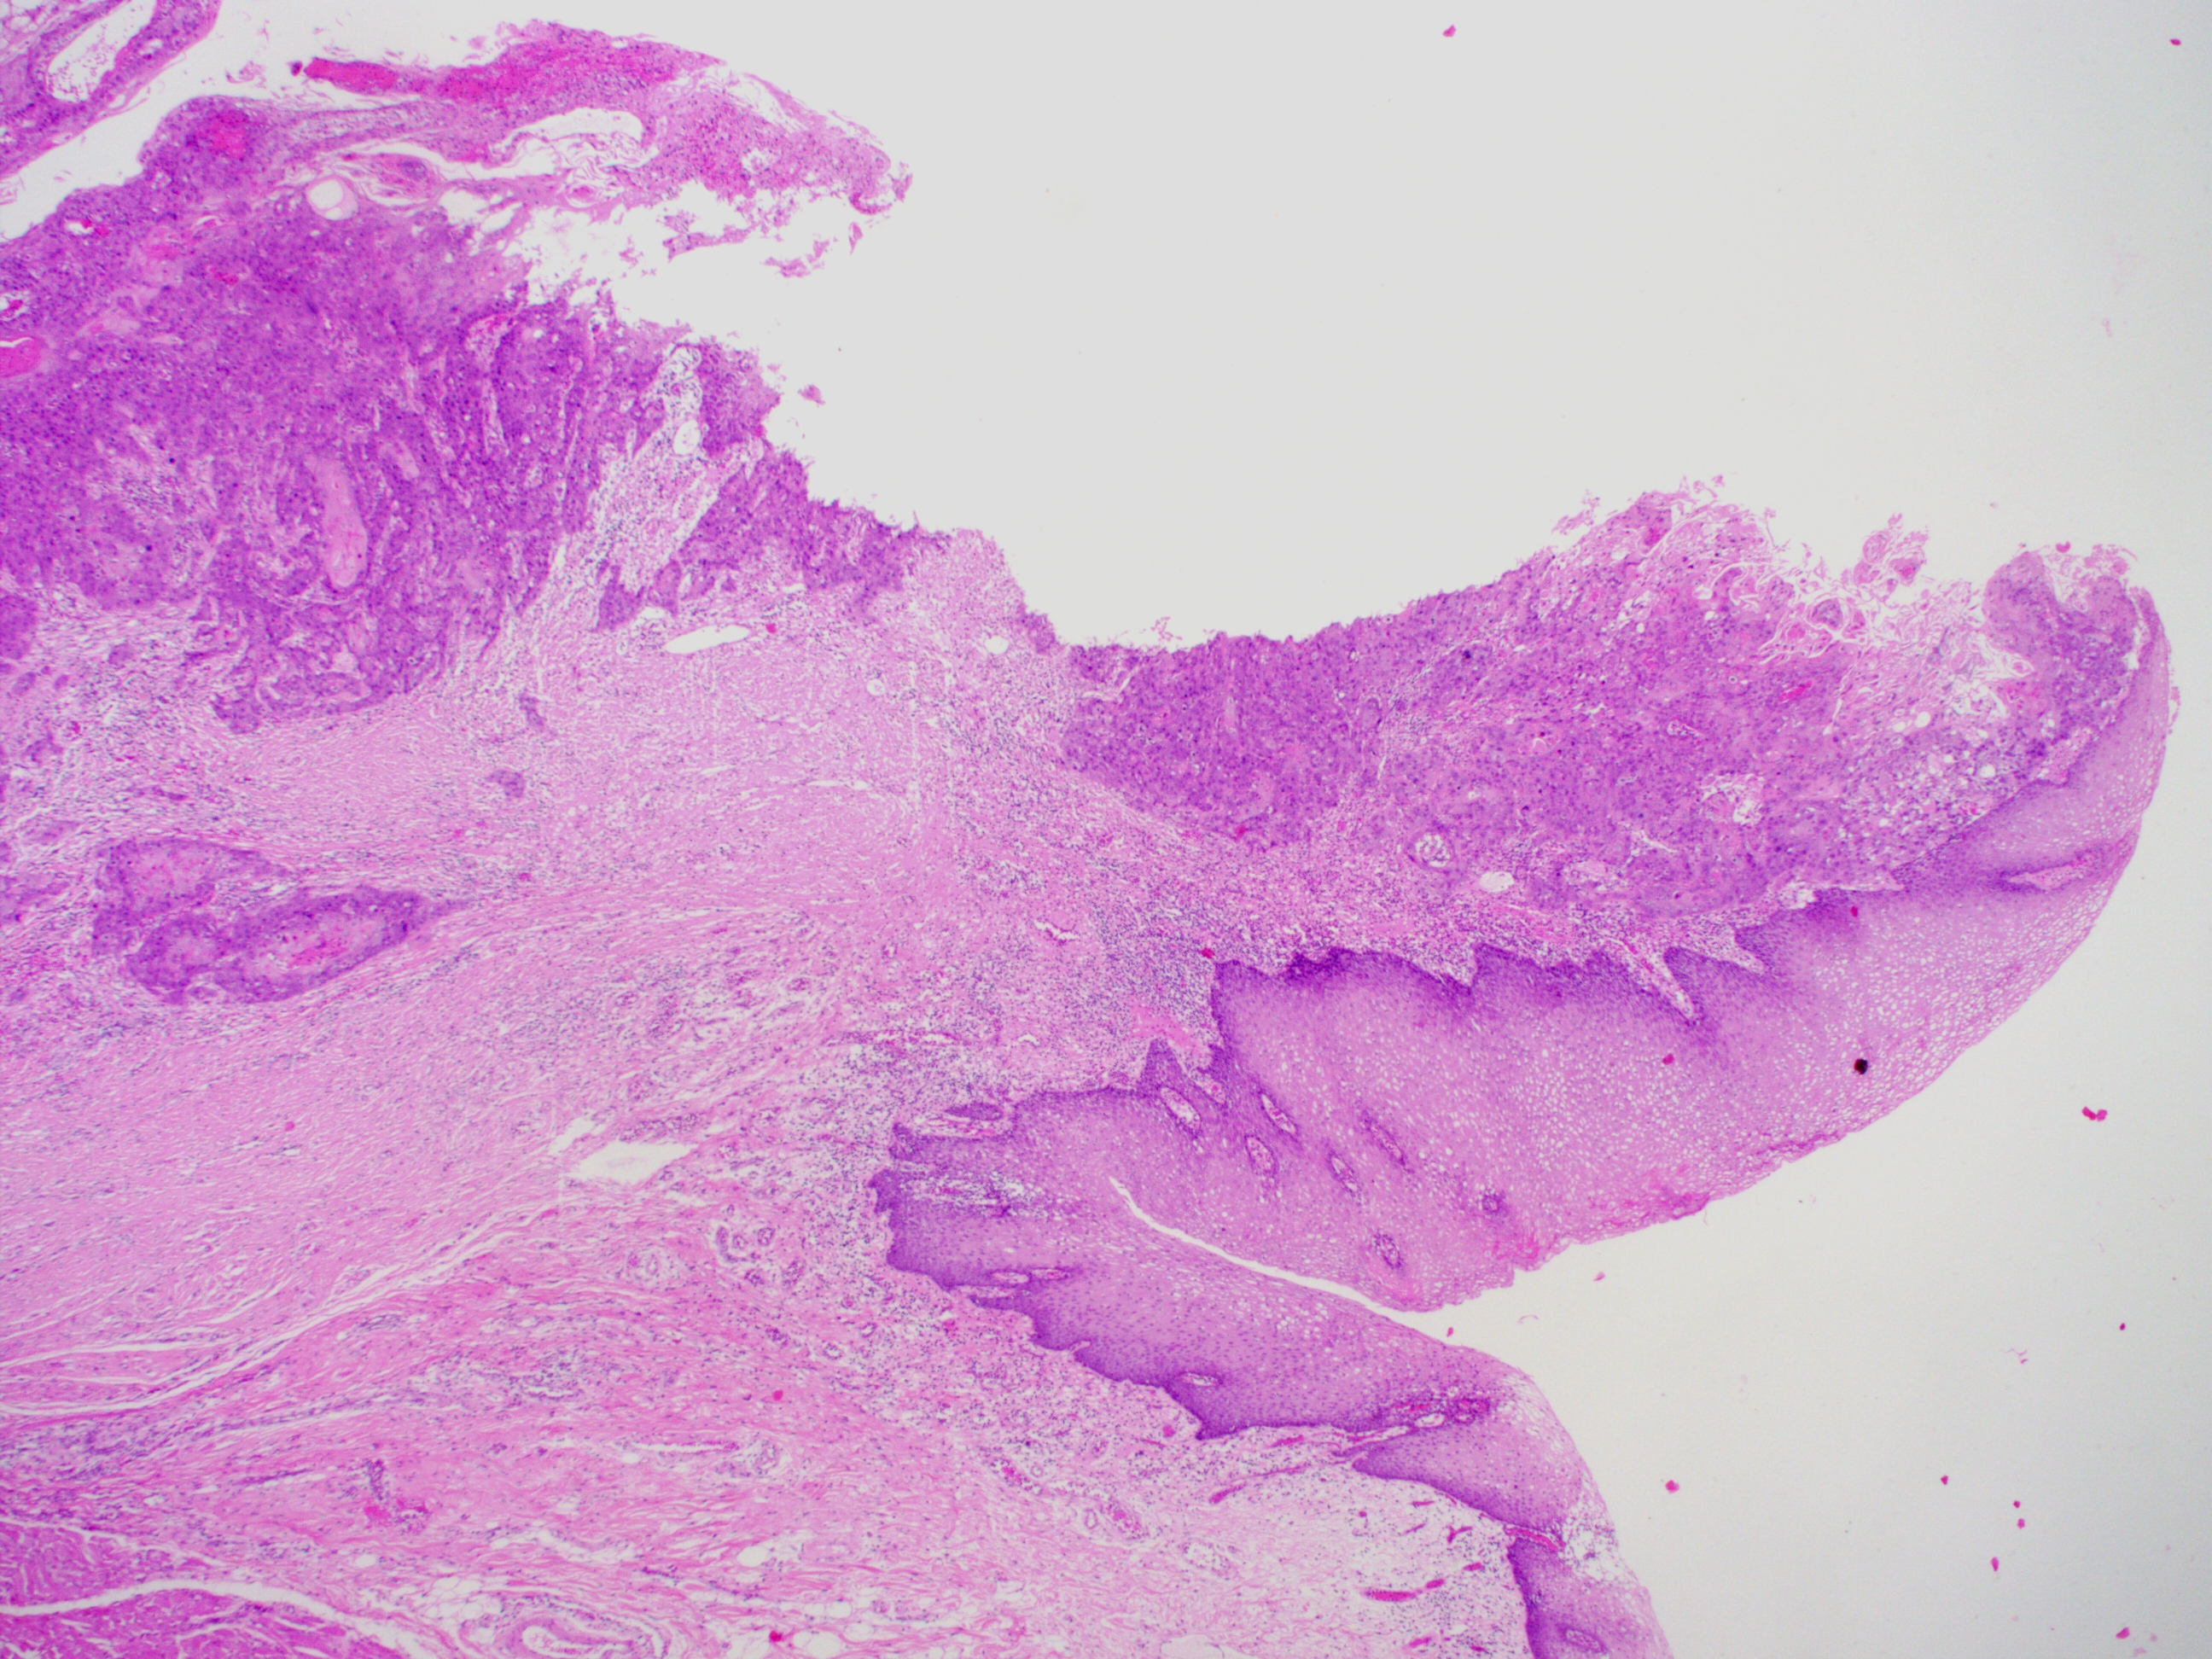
Image 1: H&E stain, total magnification 20×.
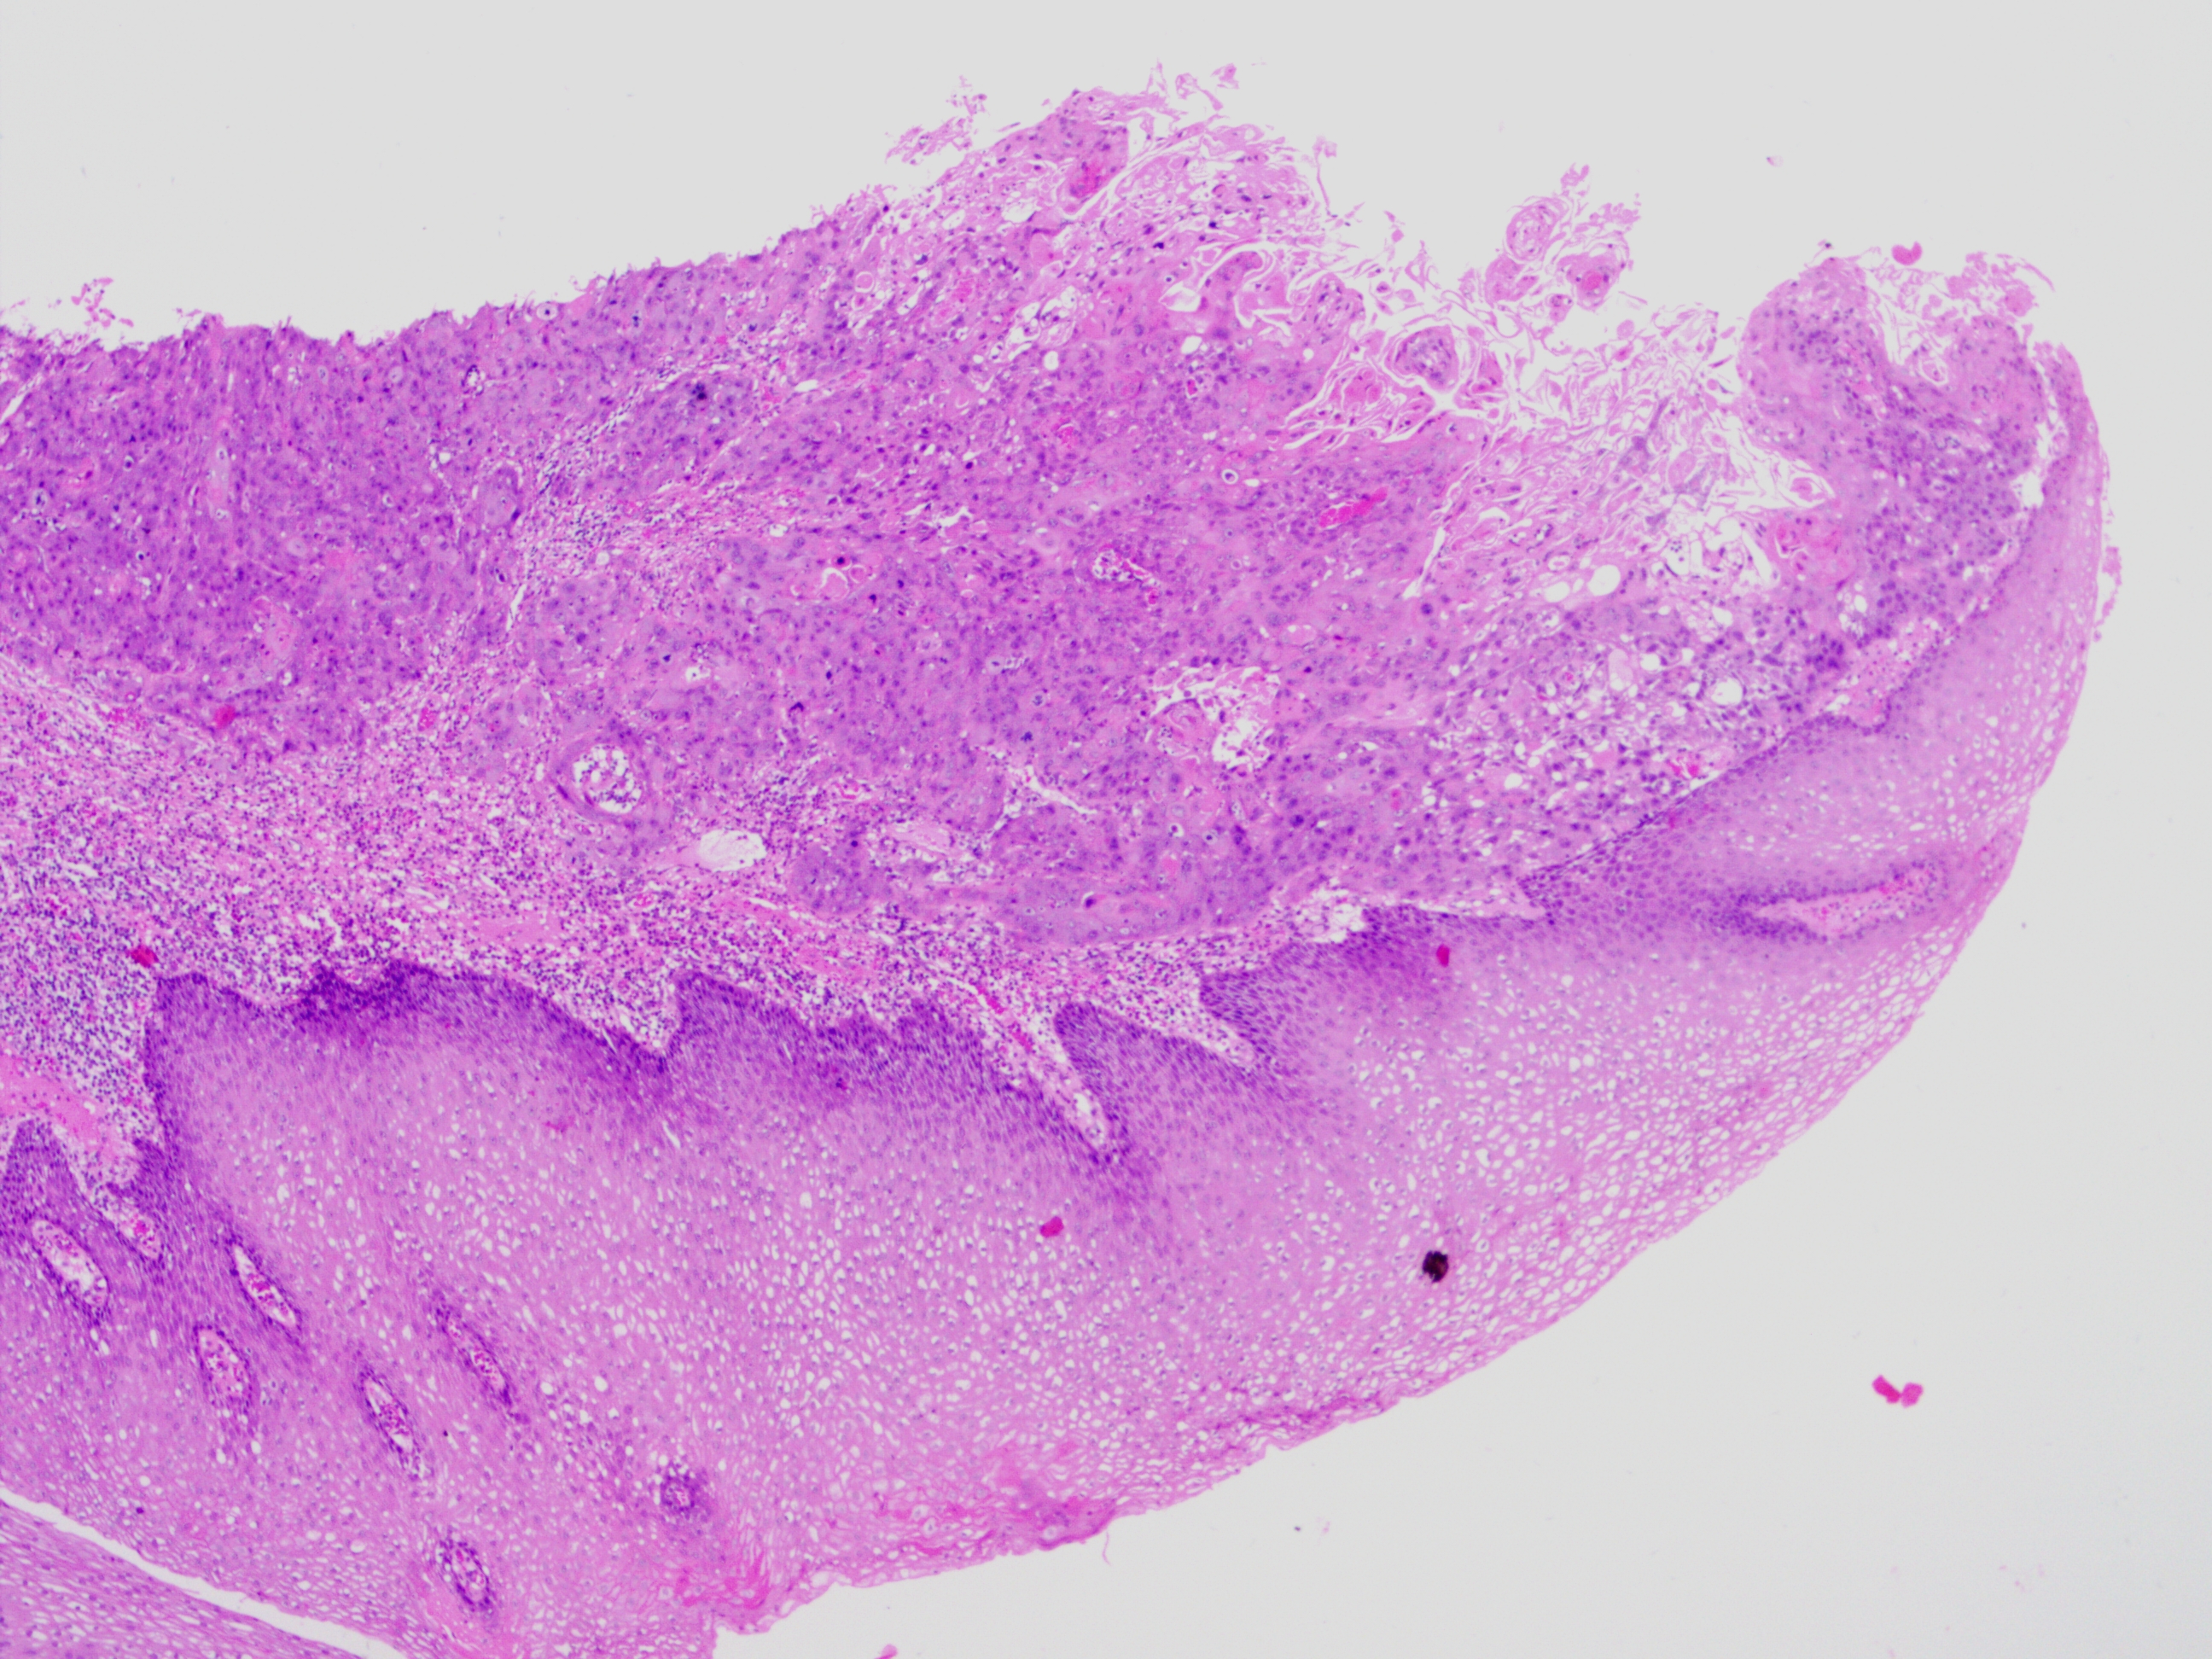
Image 2: H&E stain, total magnification 40×.
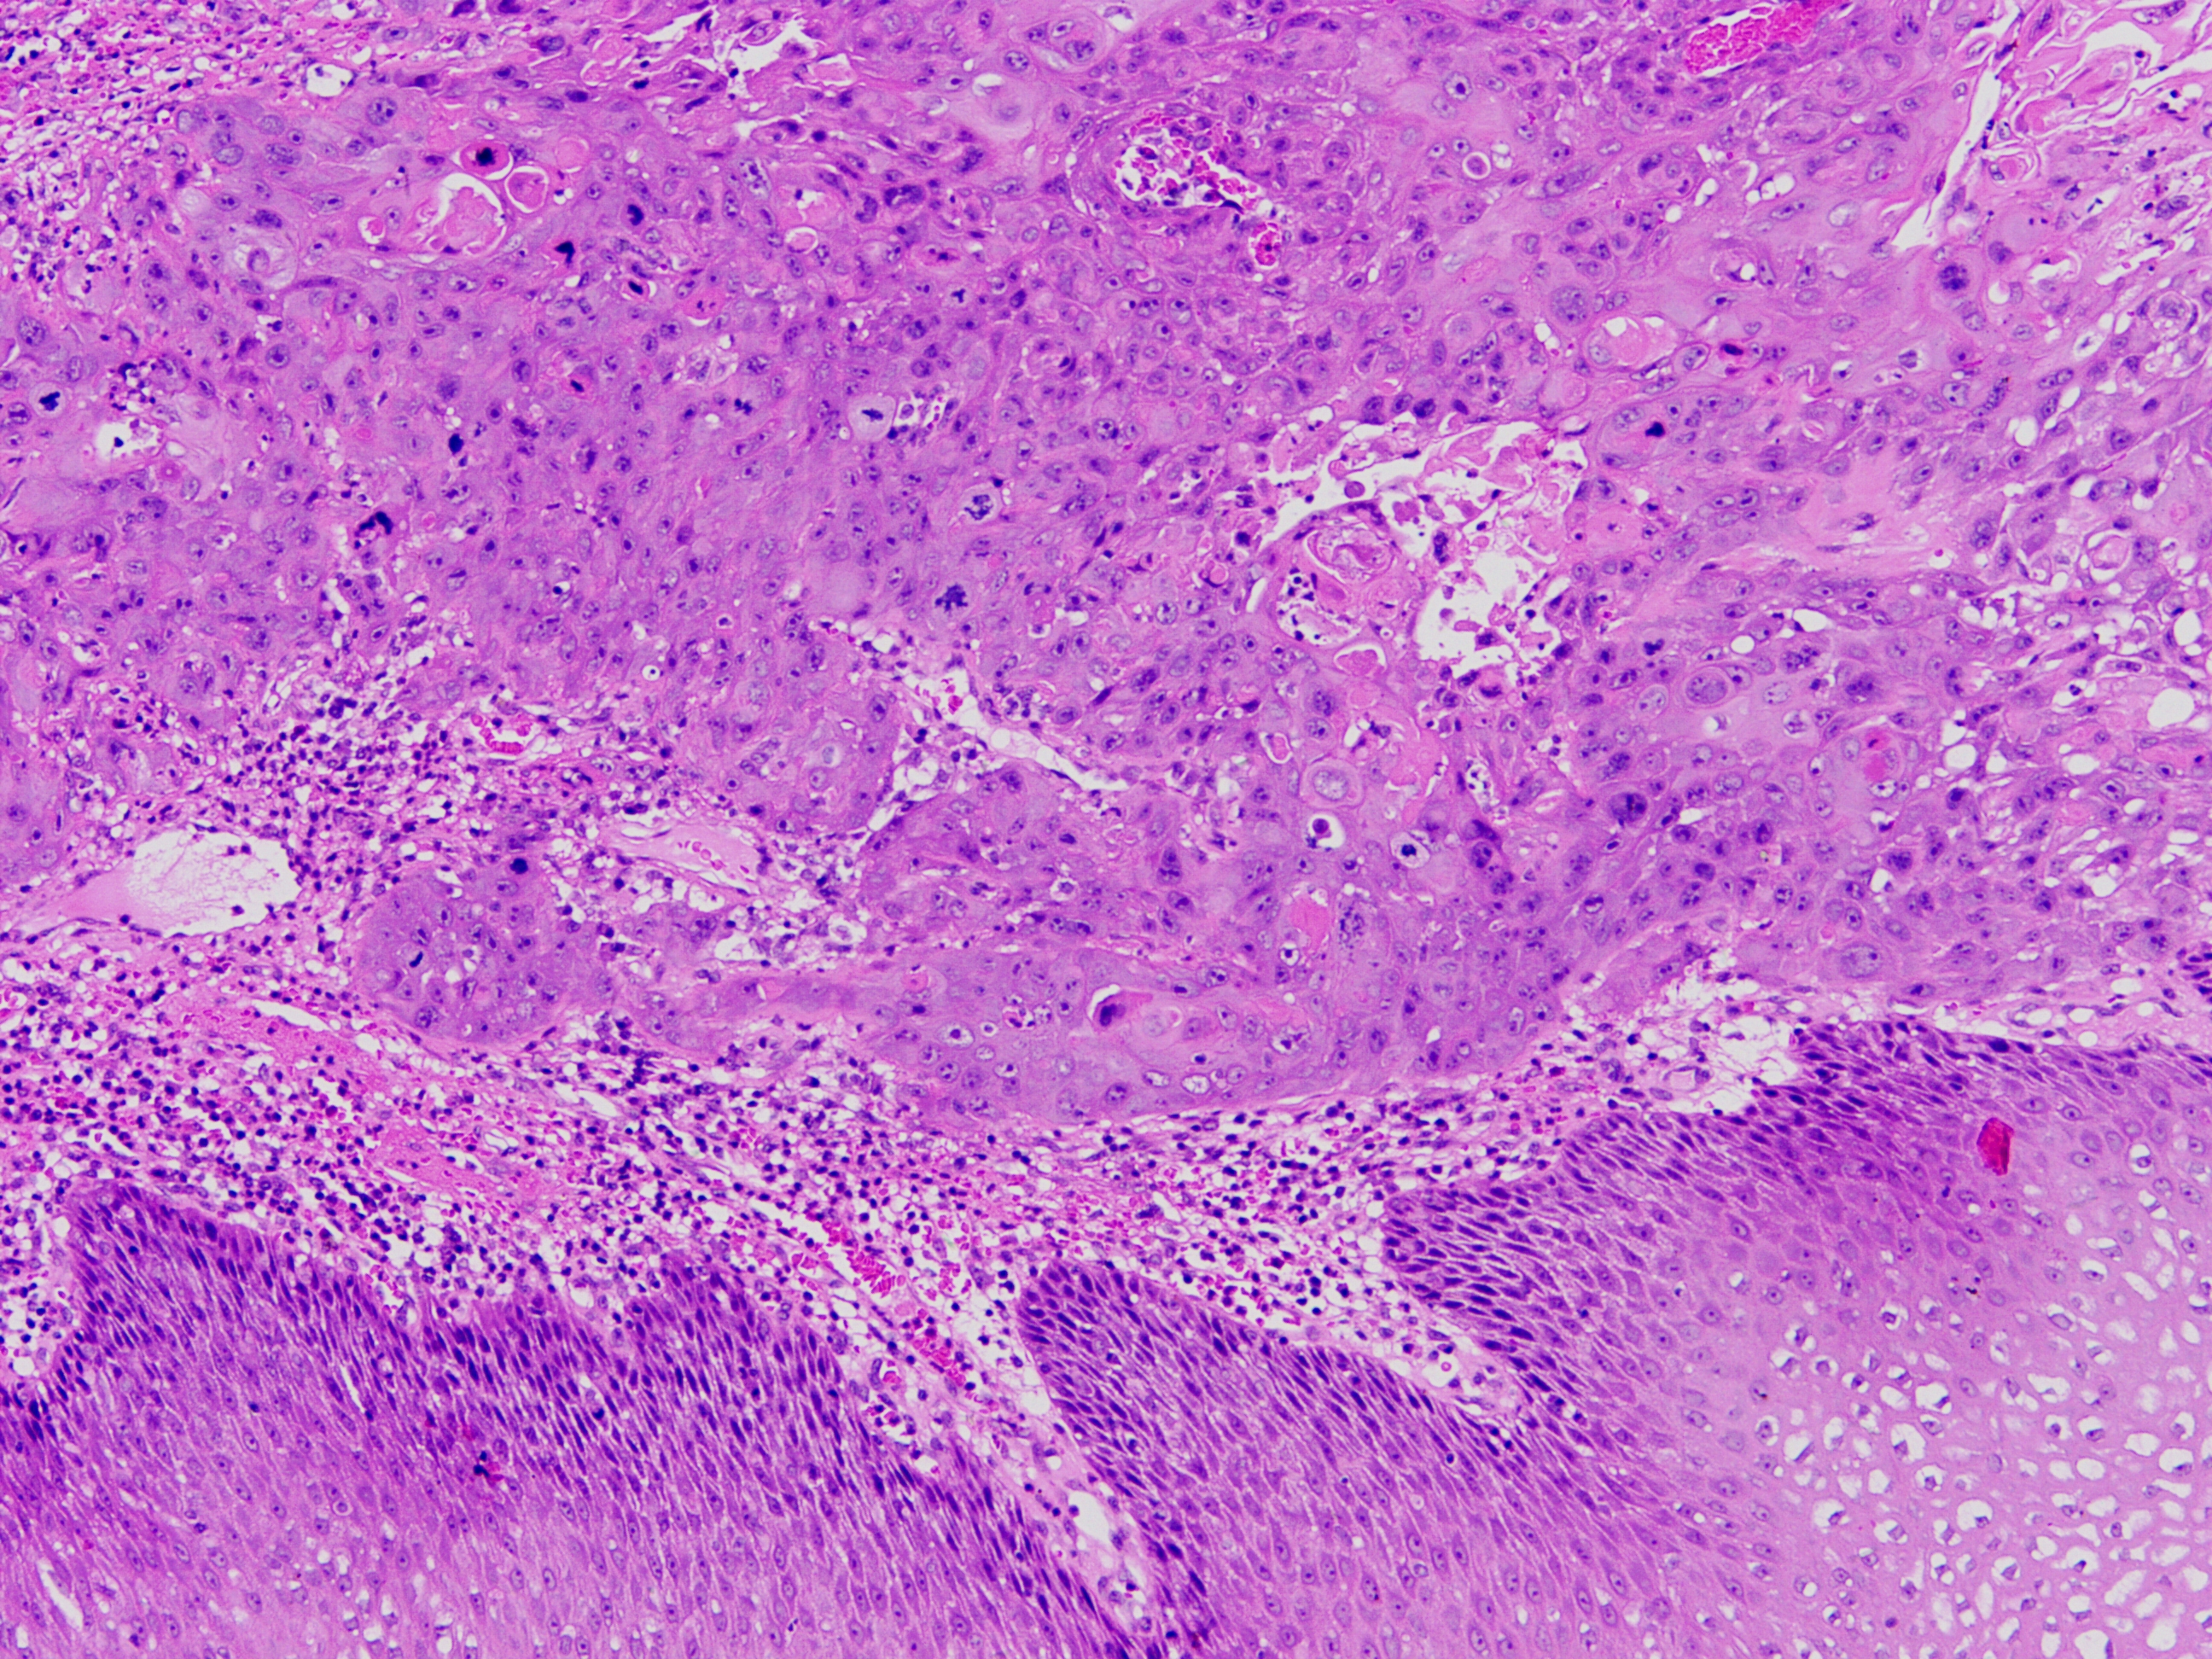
Image 3: H&E stain, total magnification 100×.
Hematoxylin and eosin section from the gingiva or jaw, with the tumor photographed through the microscope.
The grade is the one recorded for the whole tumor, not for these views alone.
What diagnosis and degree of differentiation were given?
Moderately differentiated squamous cell carcinoma of the gingiva or jaw.